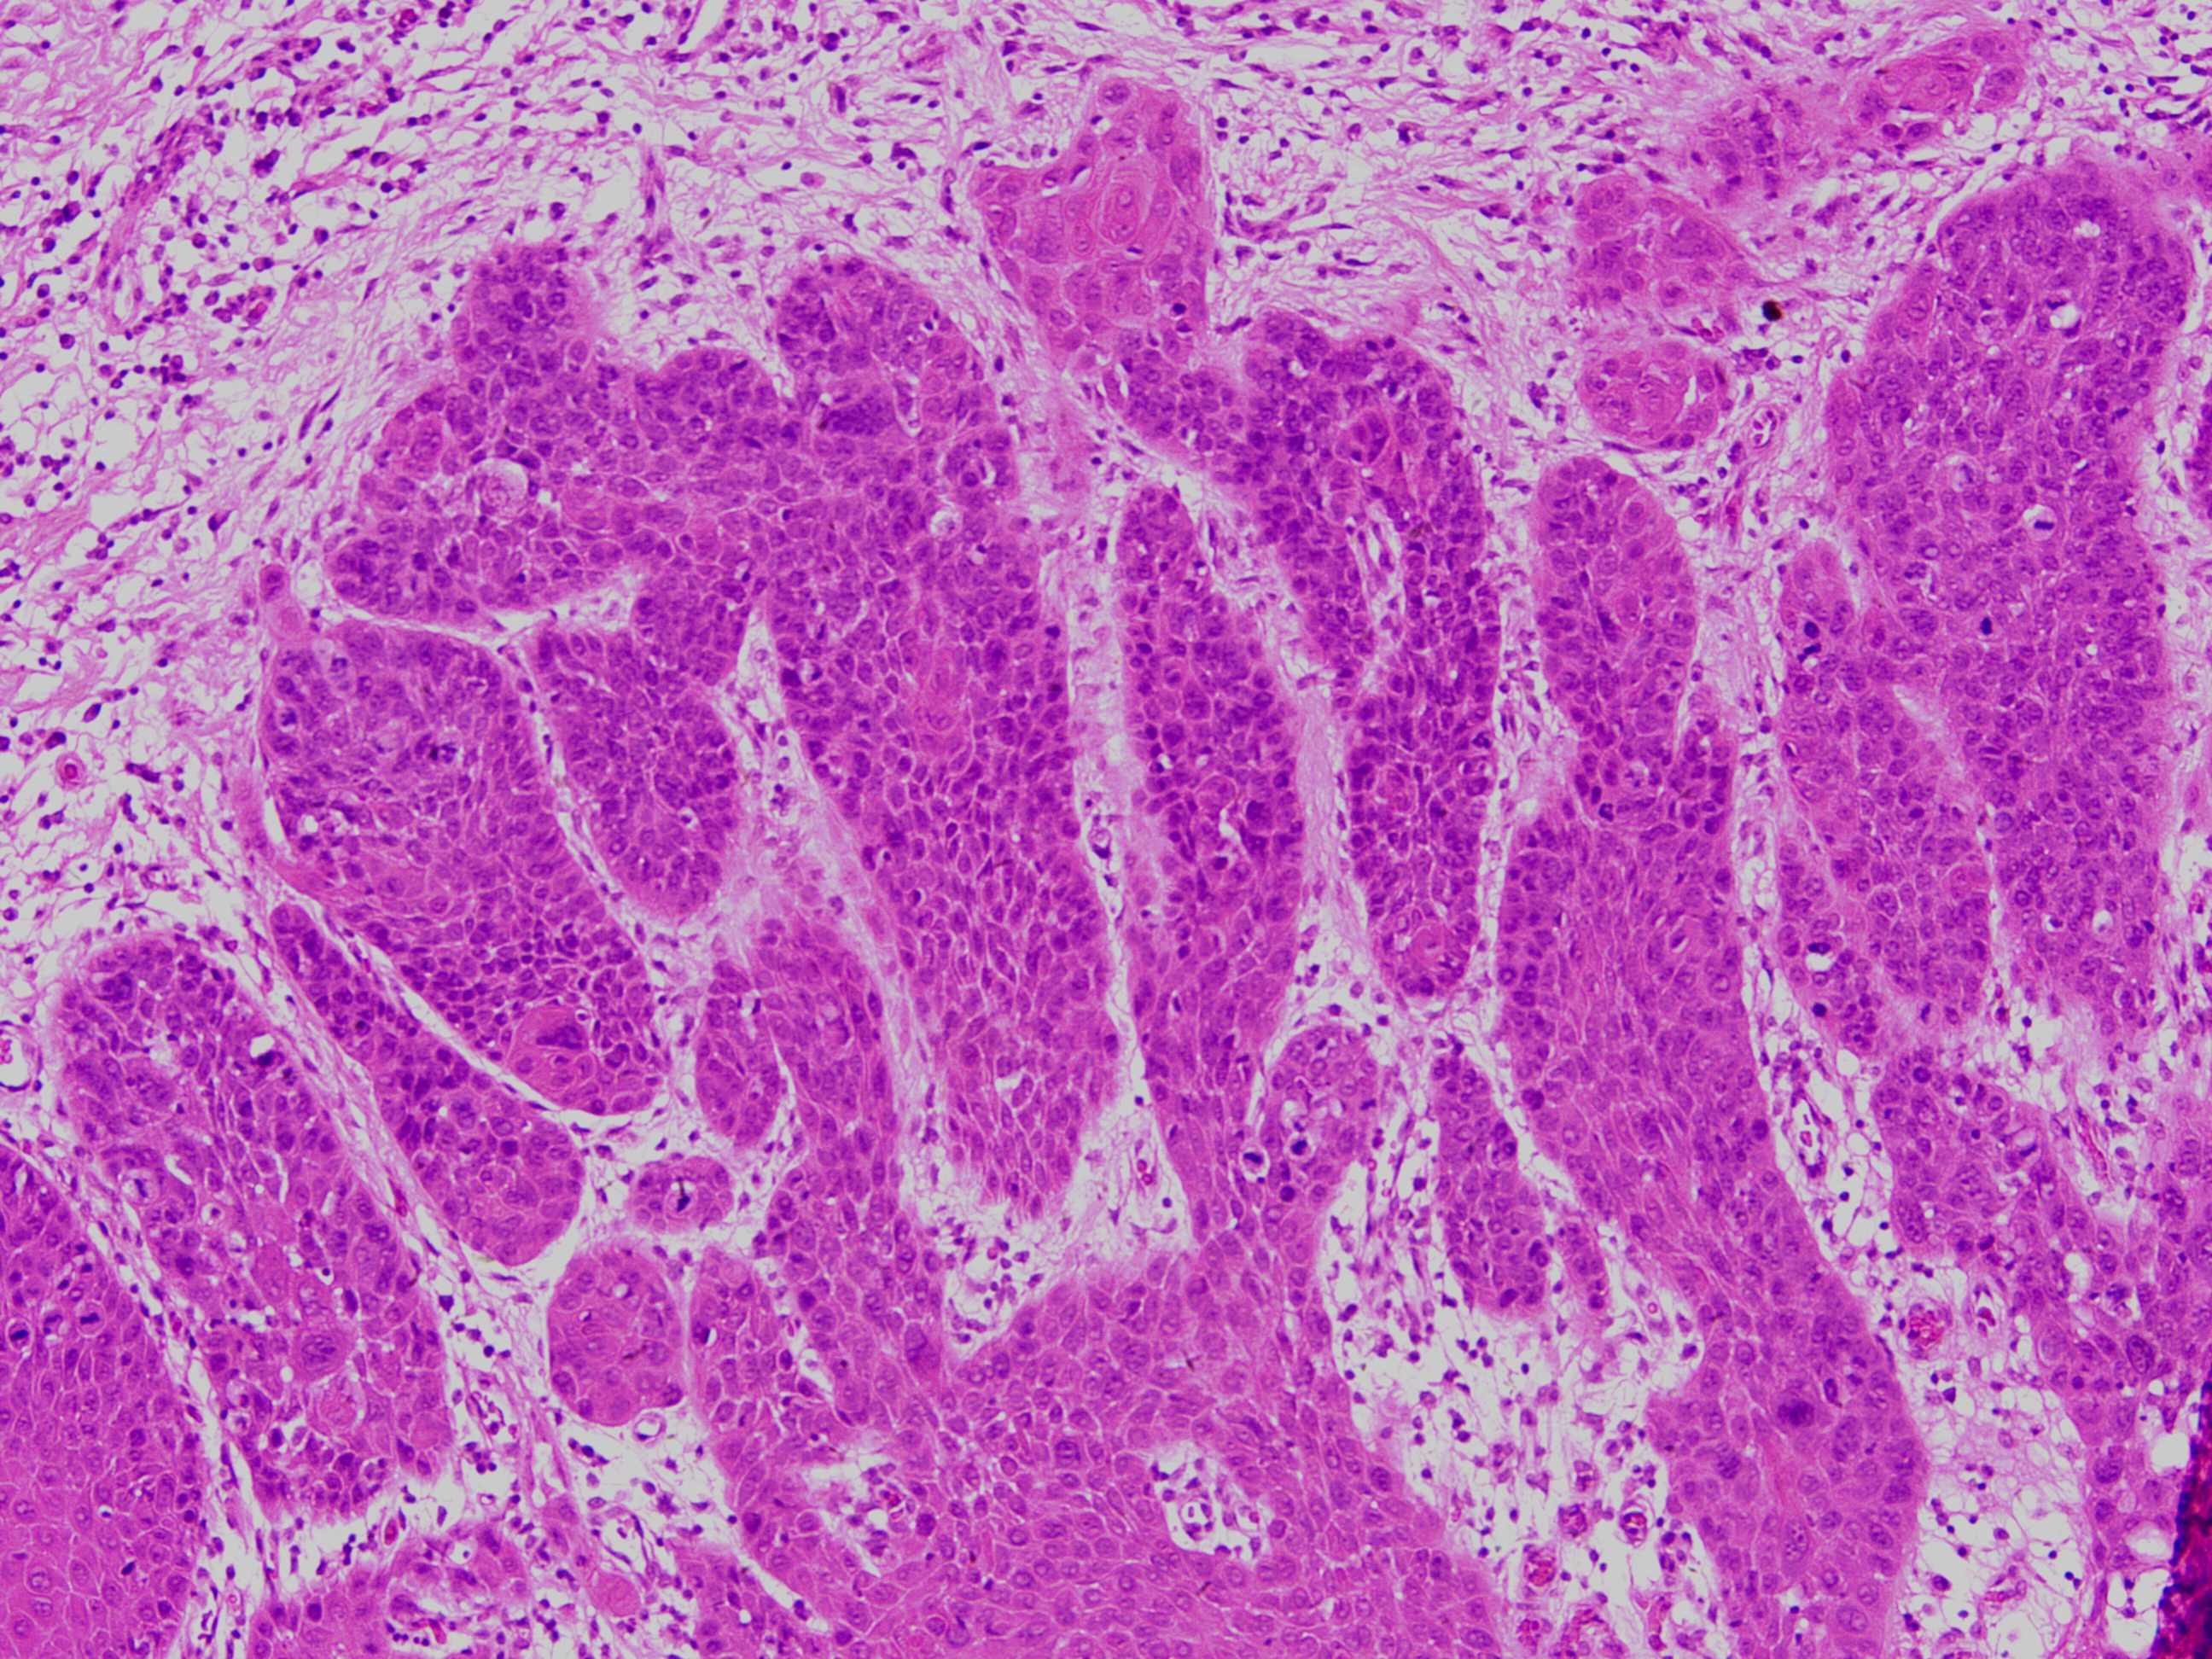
Above: 10× objective.
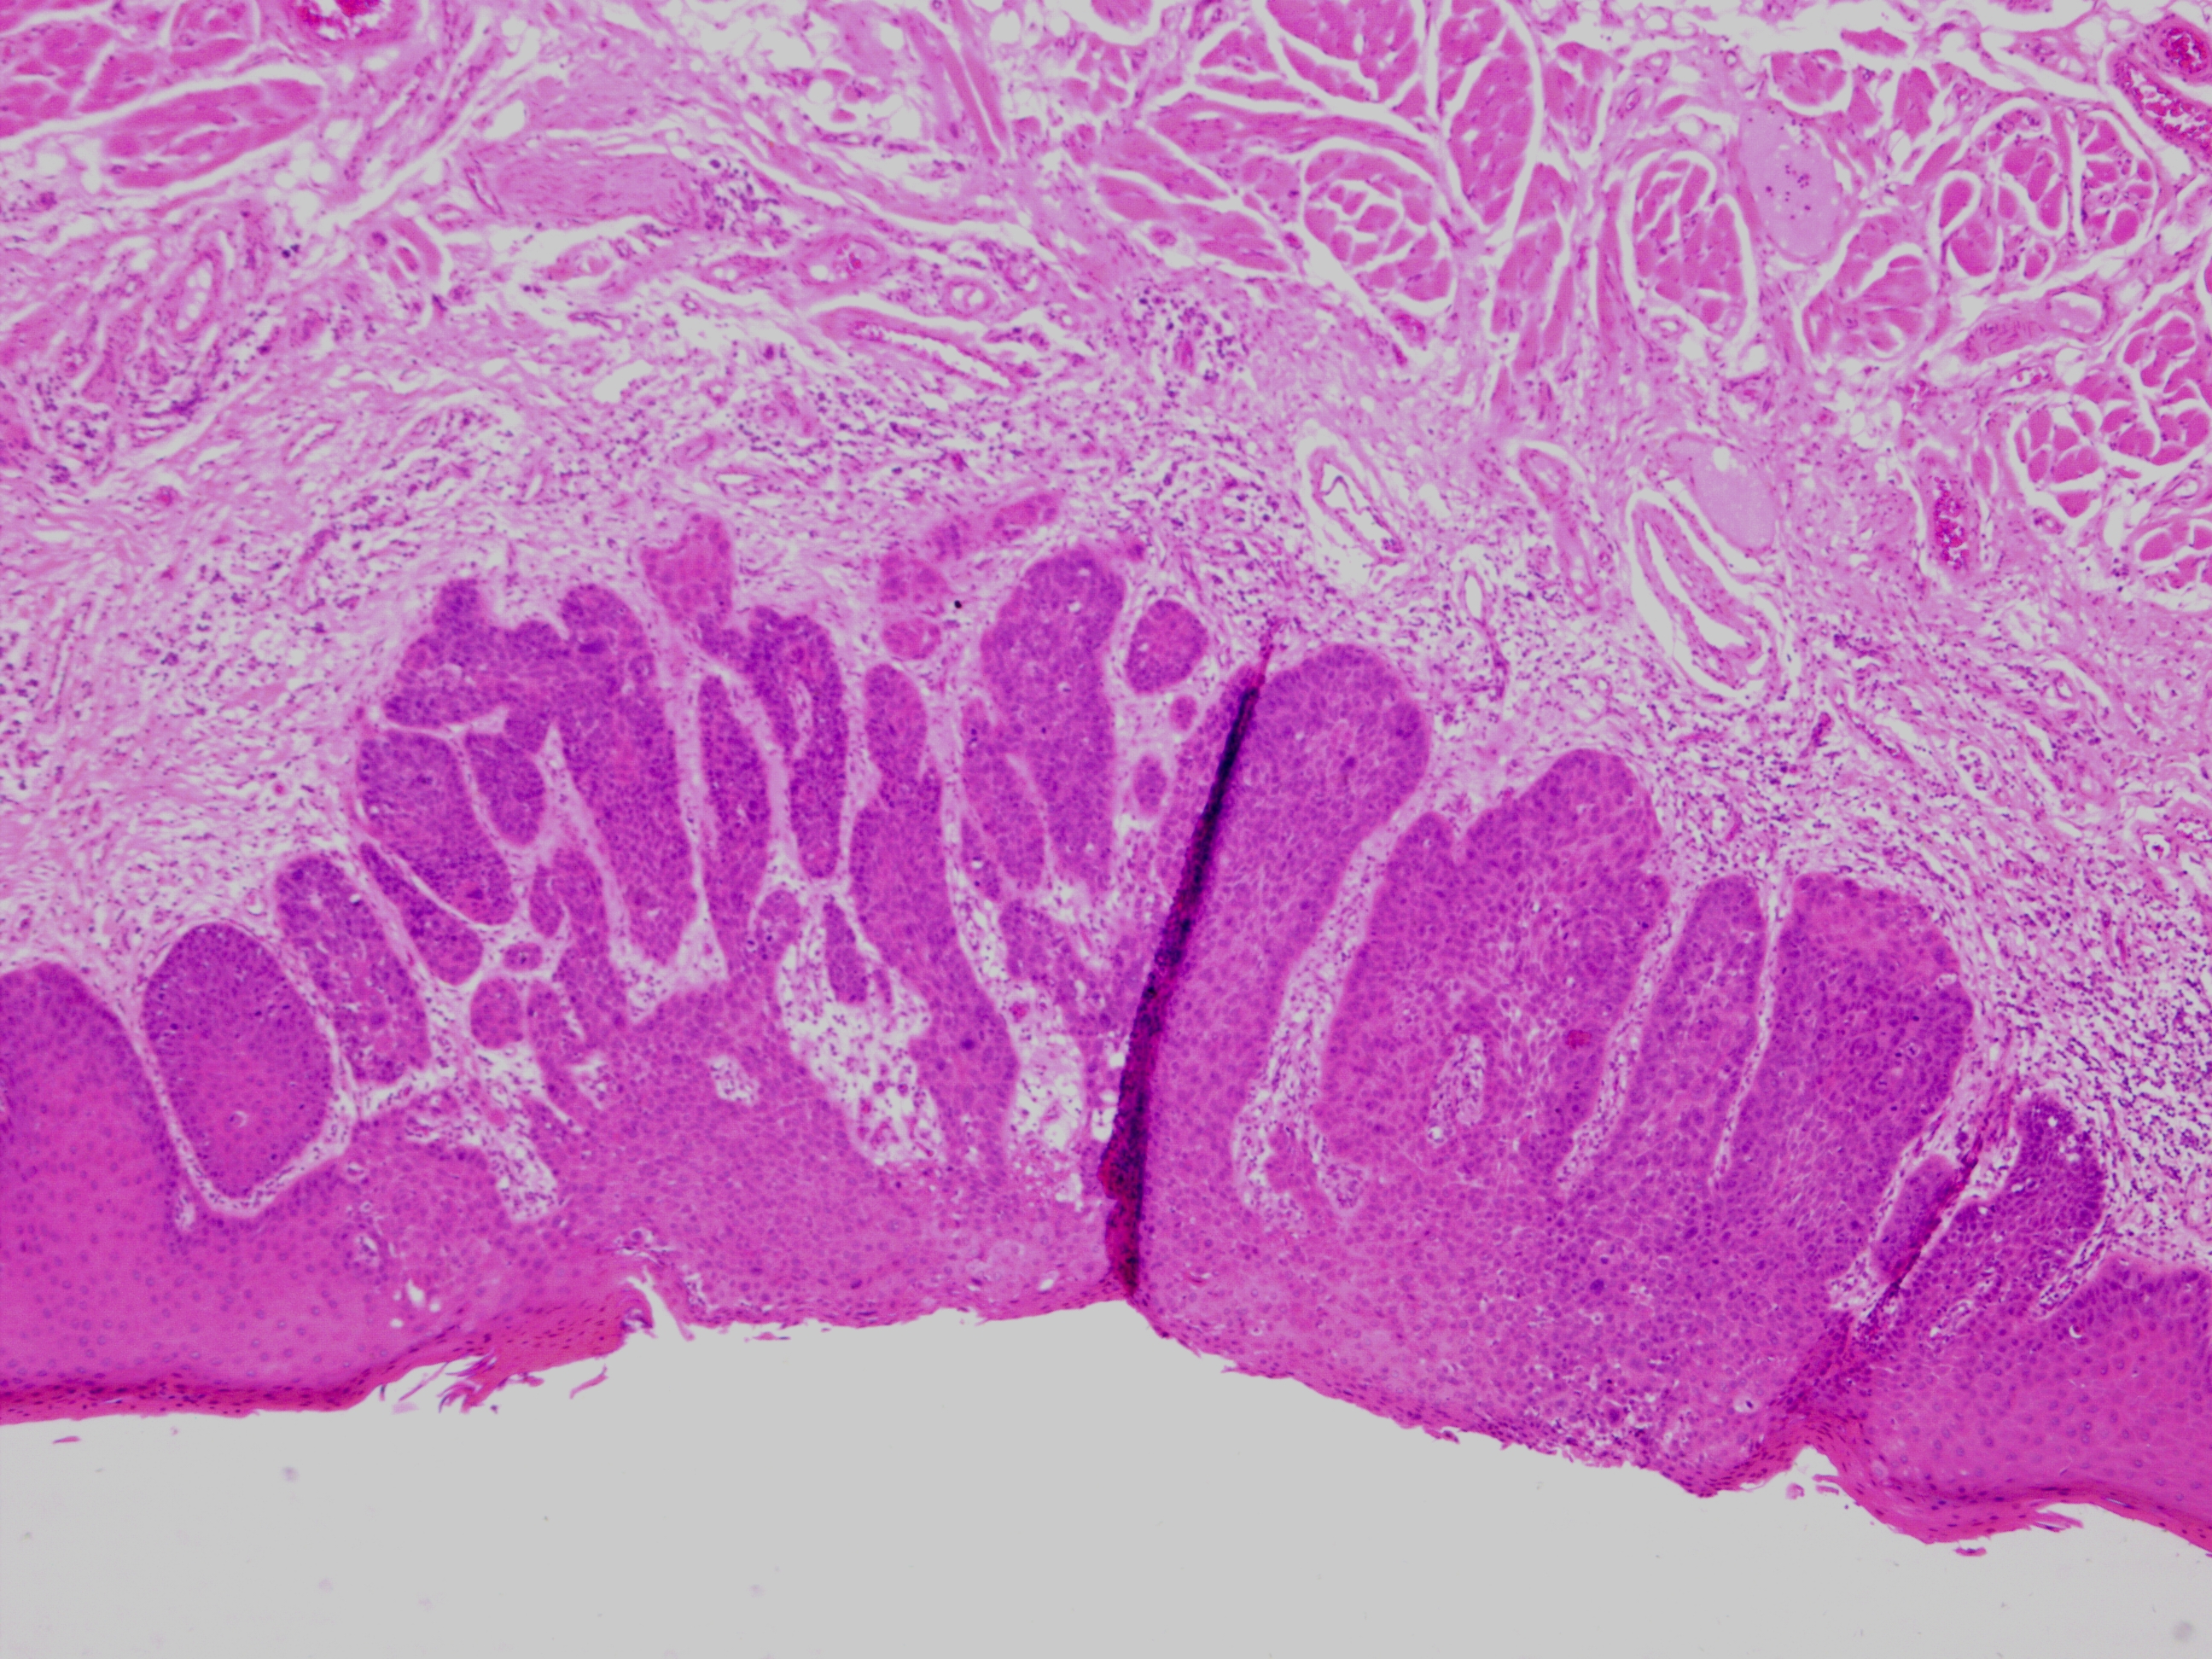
Above: 4× objective.
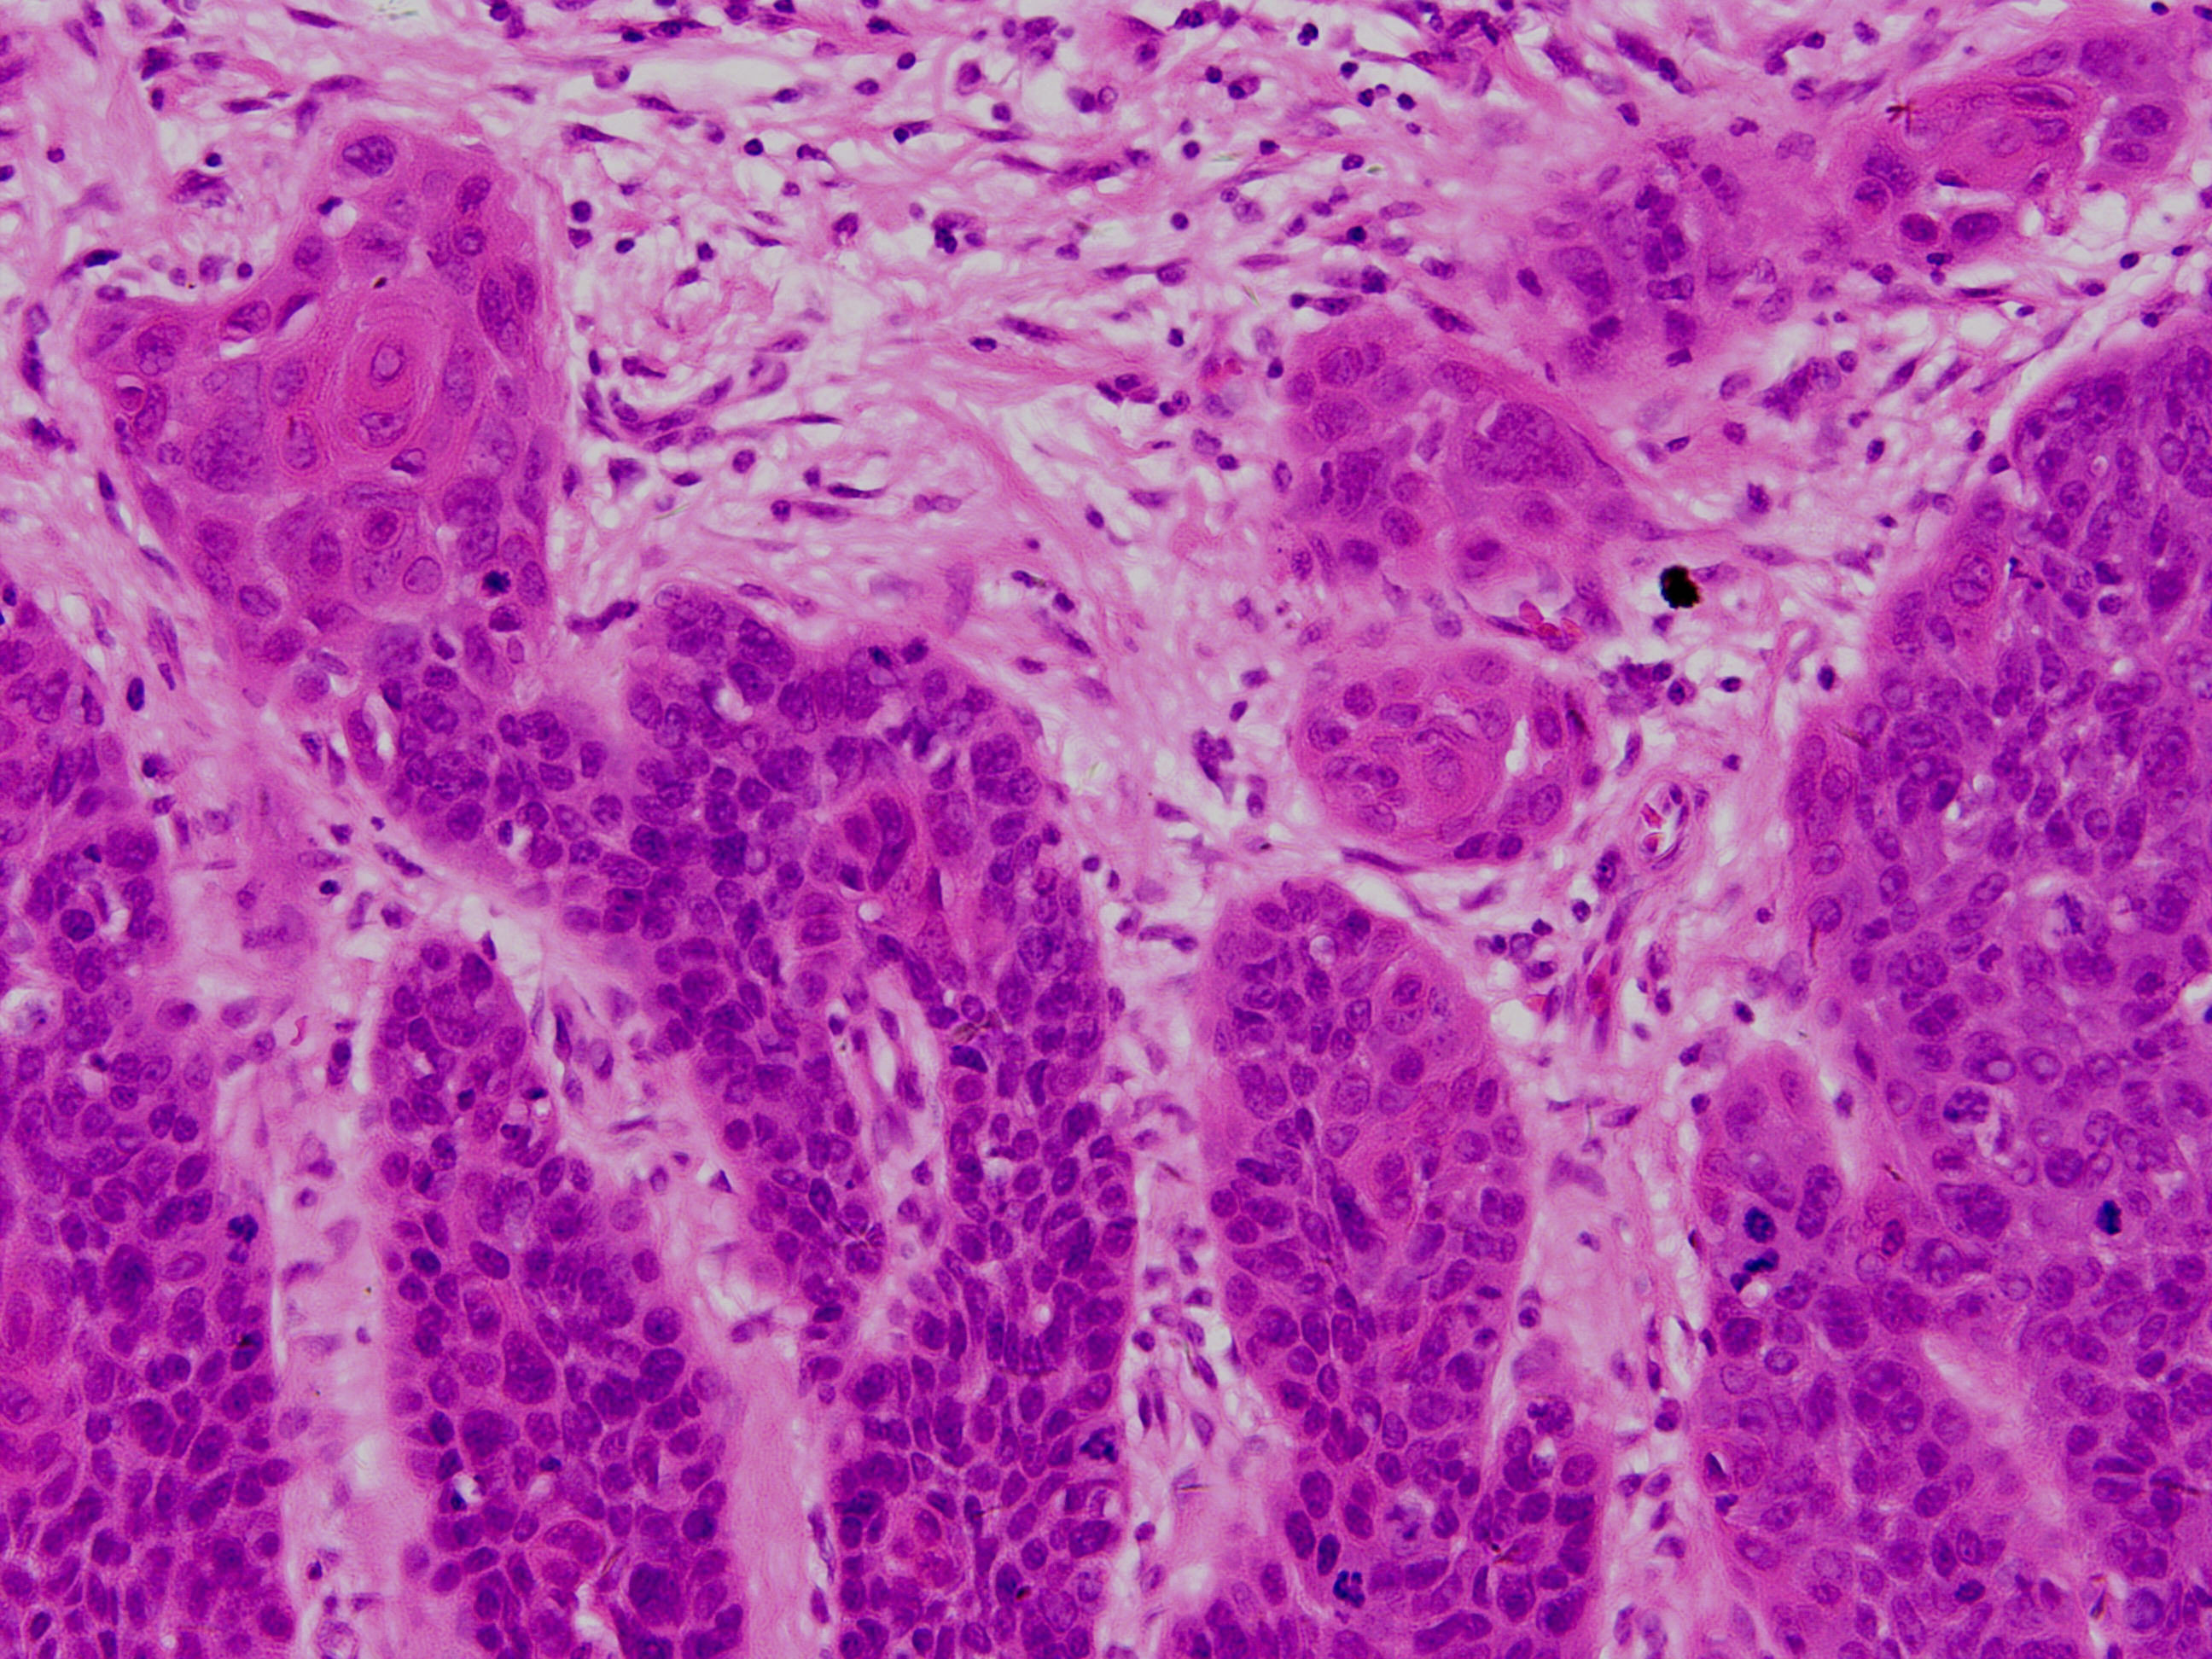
Above: 20× objective.
Hematoxylin and eosin section from the tongue, with the lesion photographed through the microscope.
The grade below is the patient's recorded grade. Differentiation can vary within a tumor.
{"diagnosis": "oral squamous cell carcinoma", "differentiation": "moderately differentiated"}